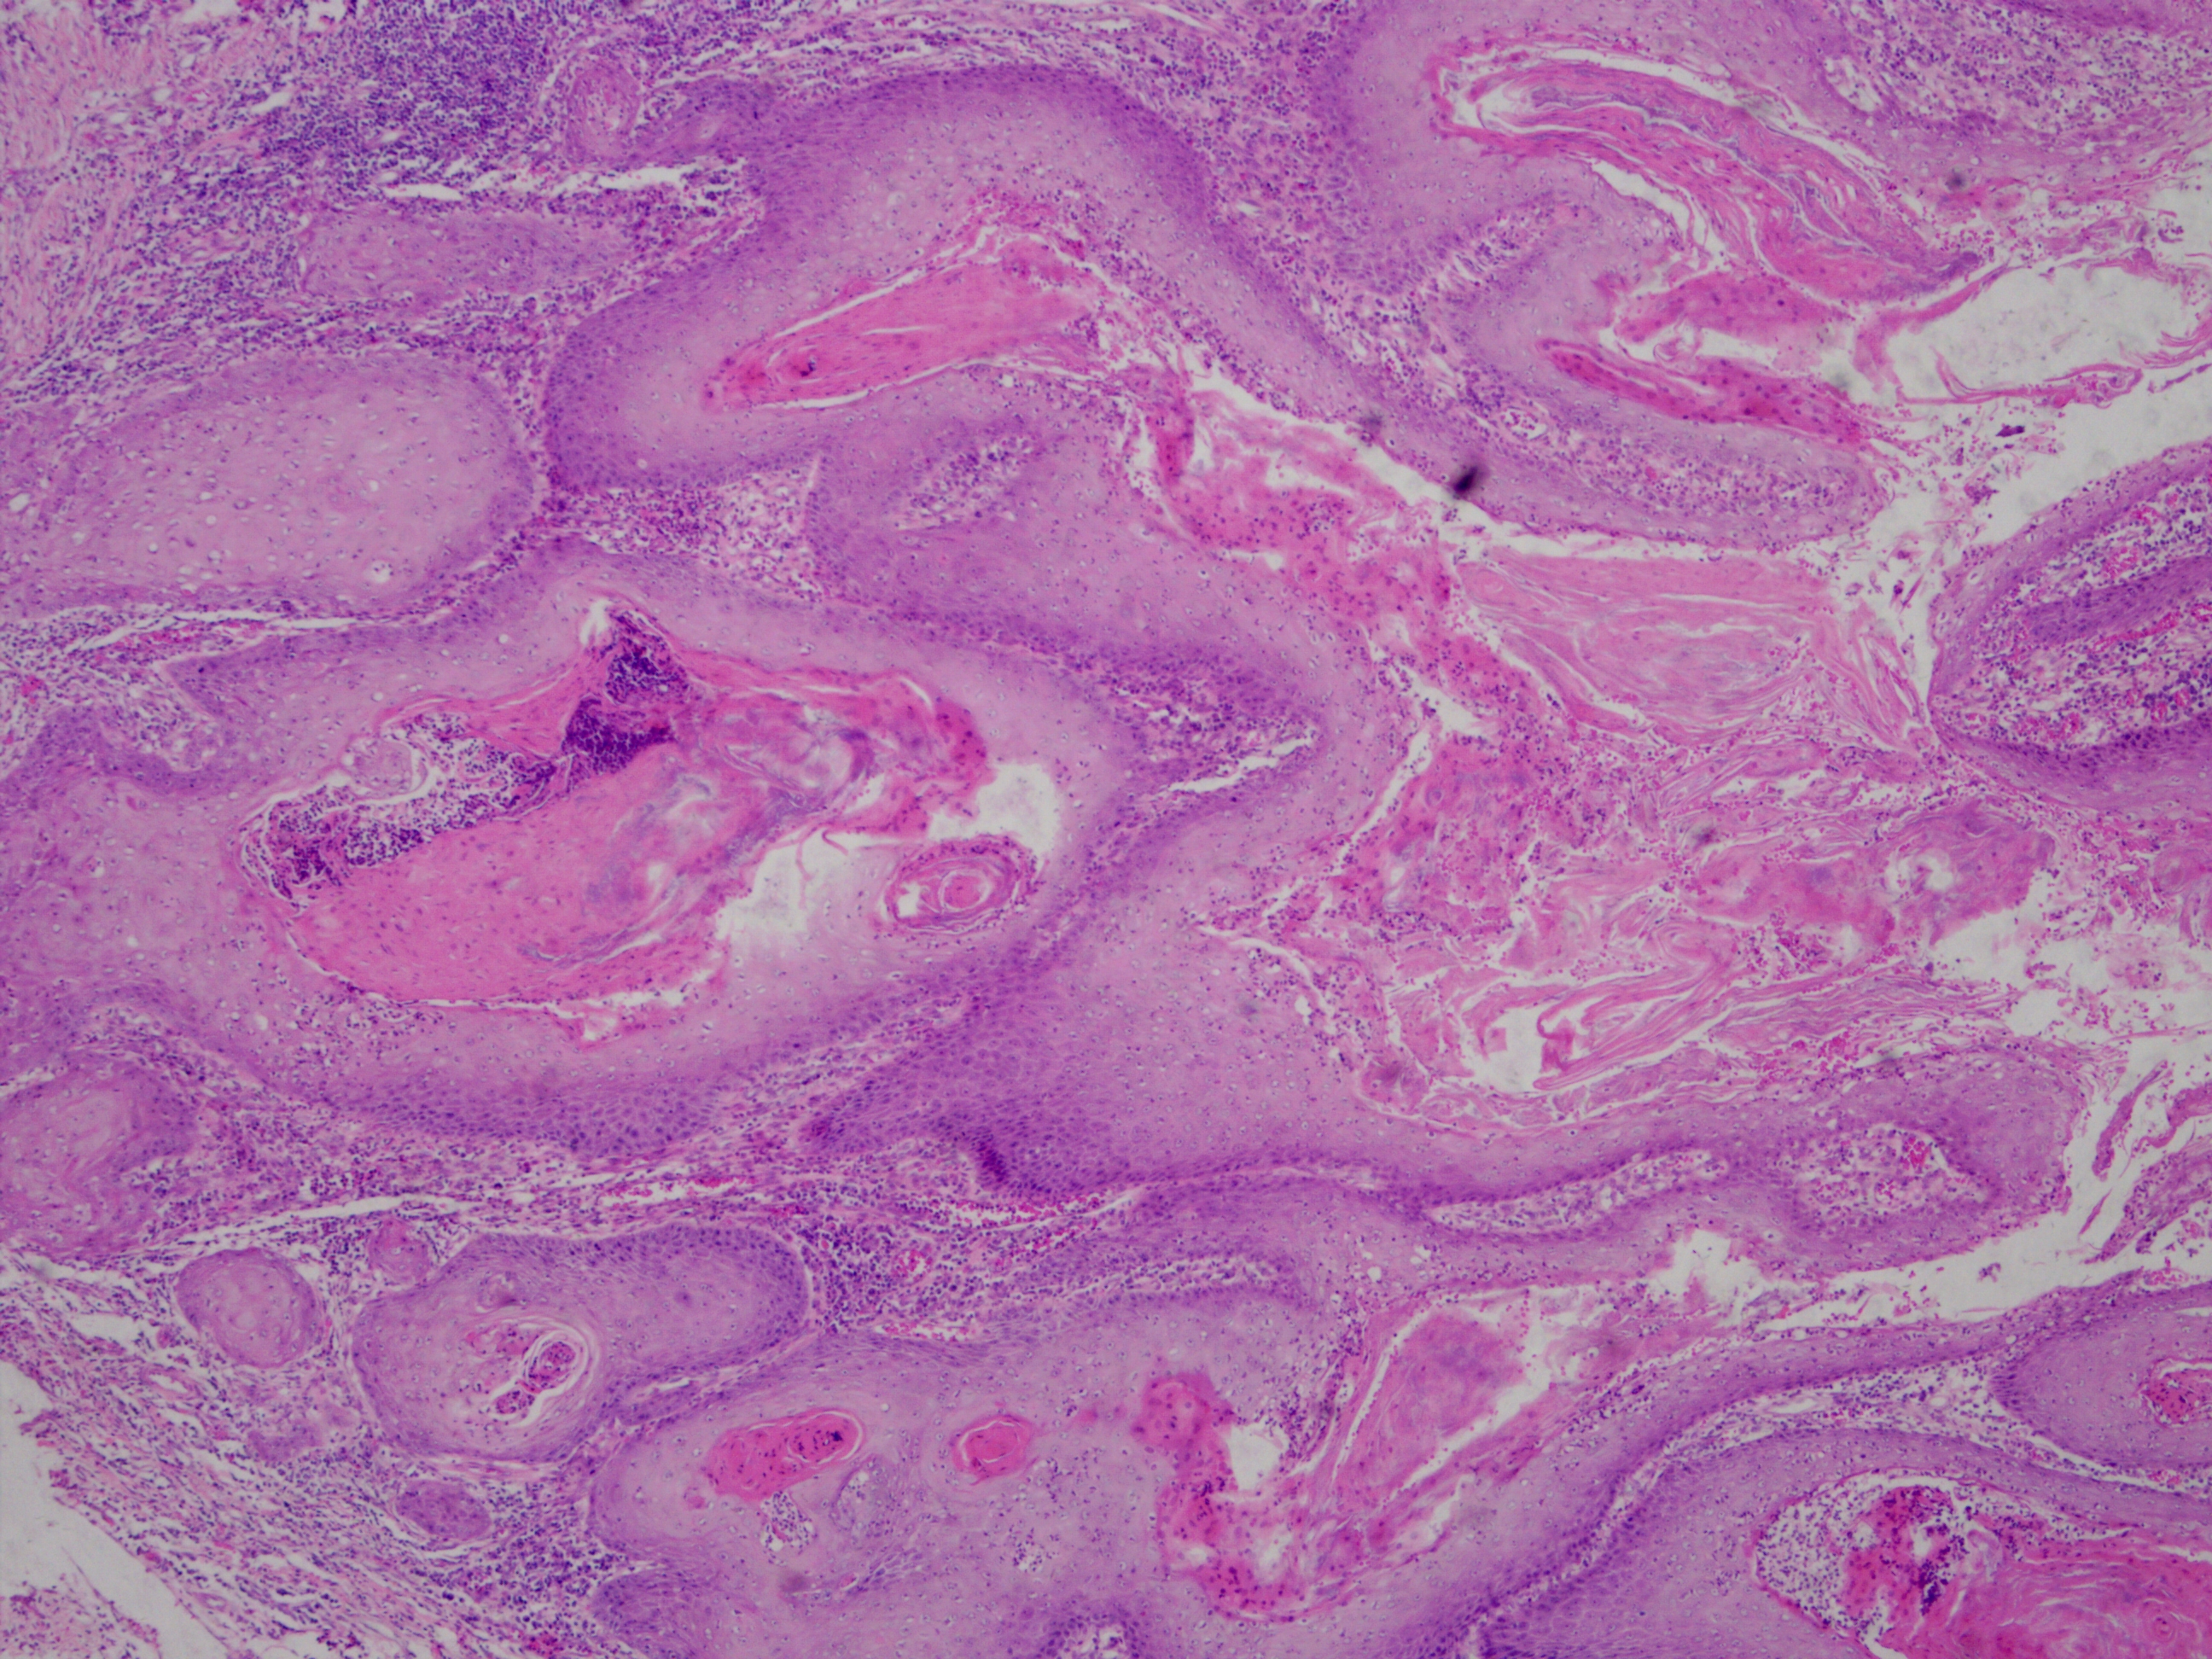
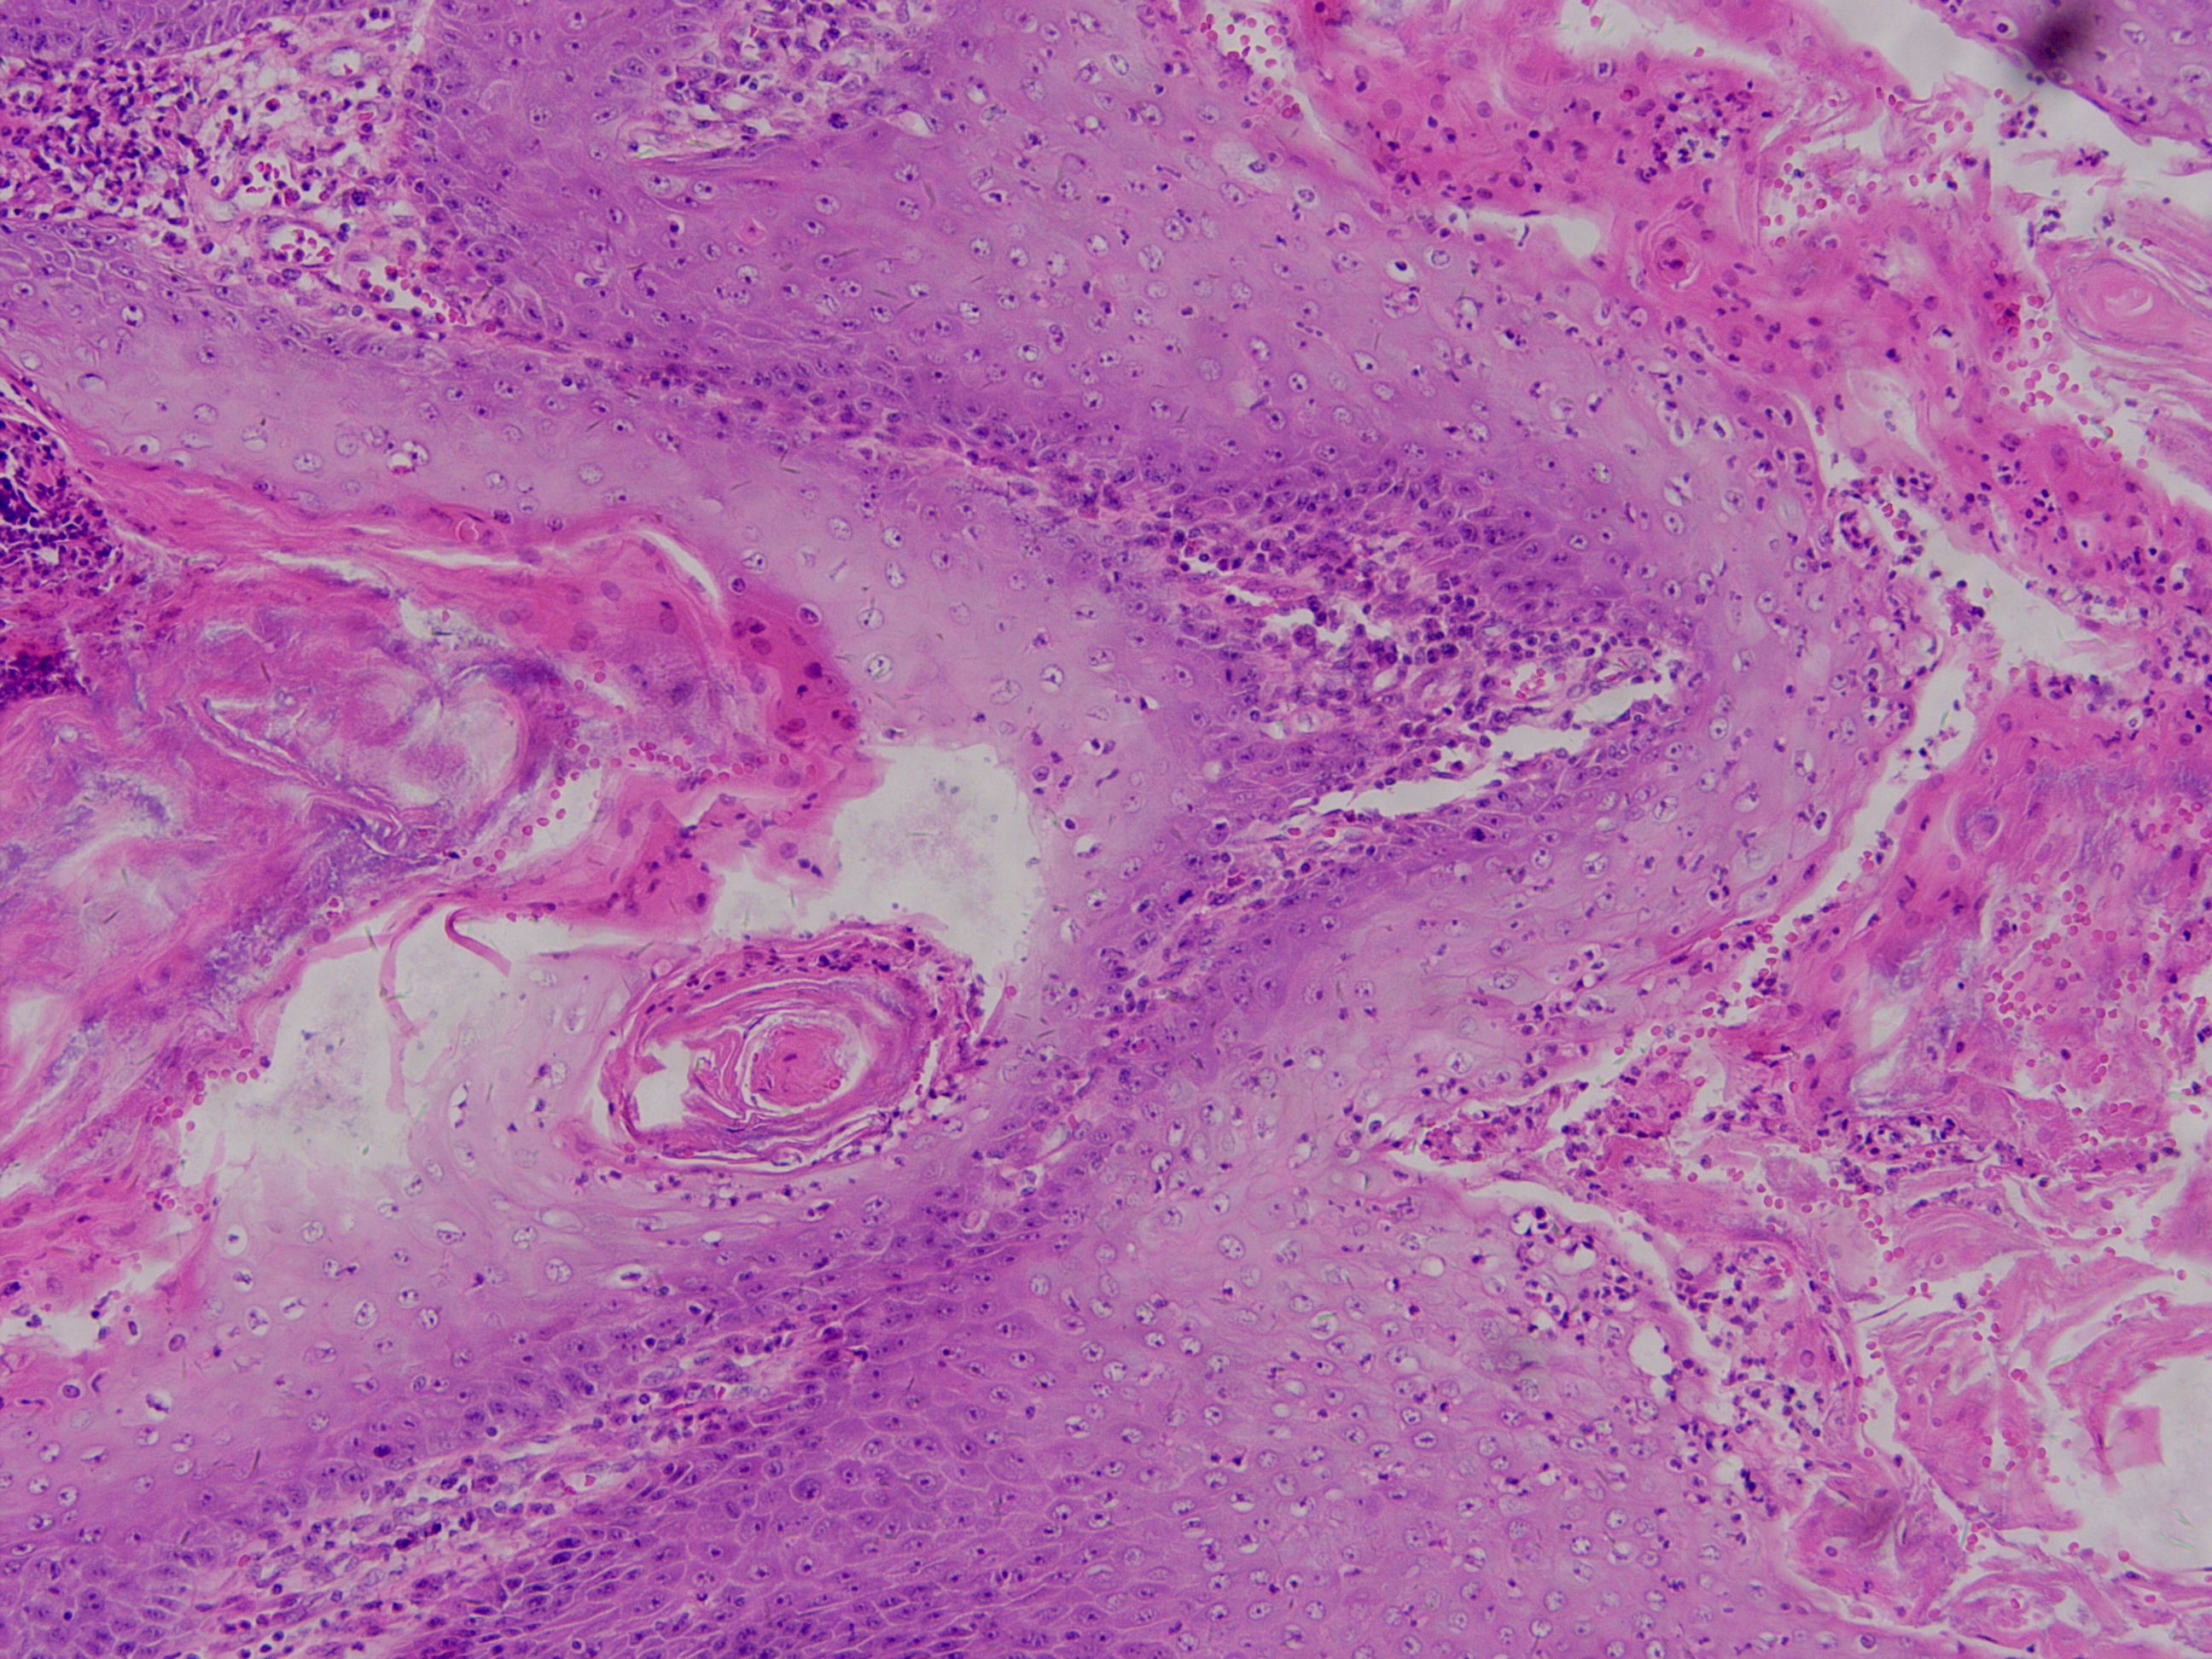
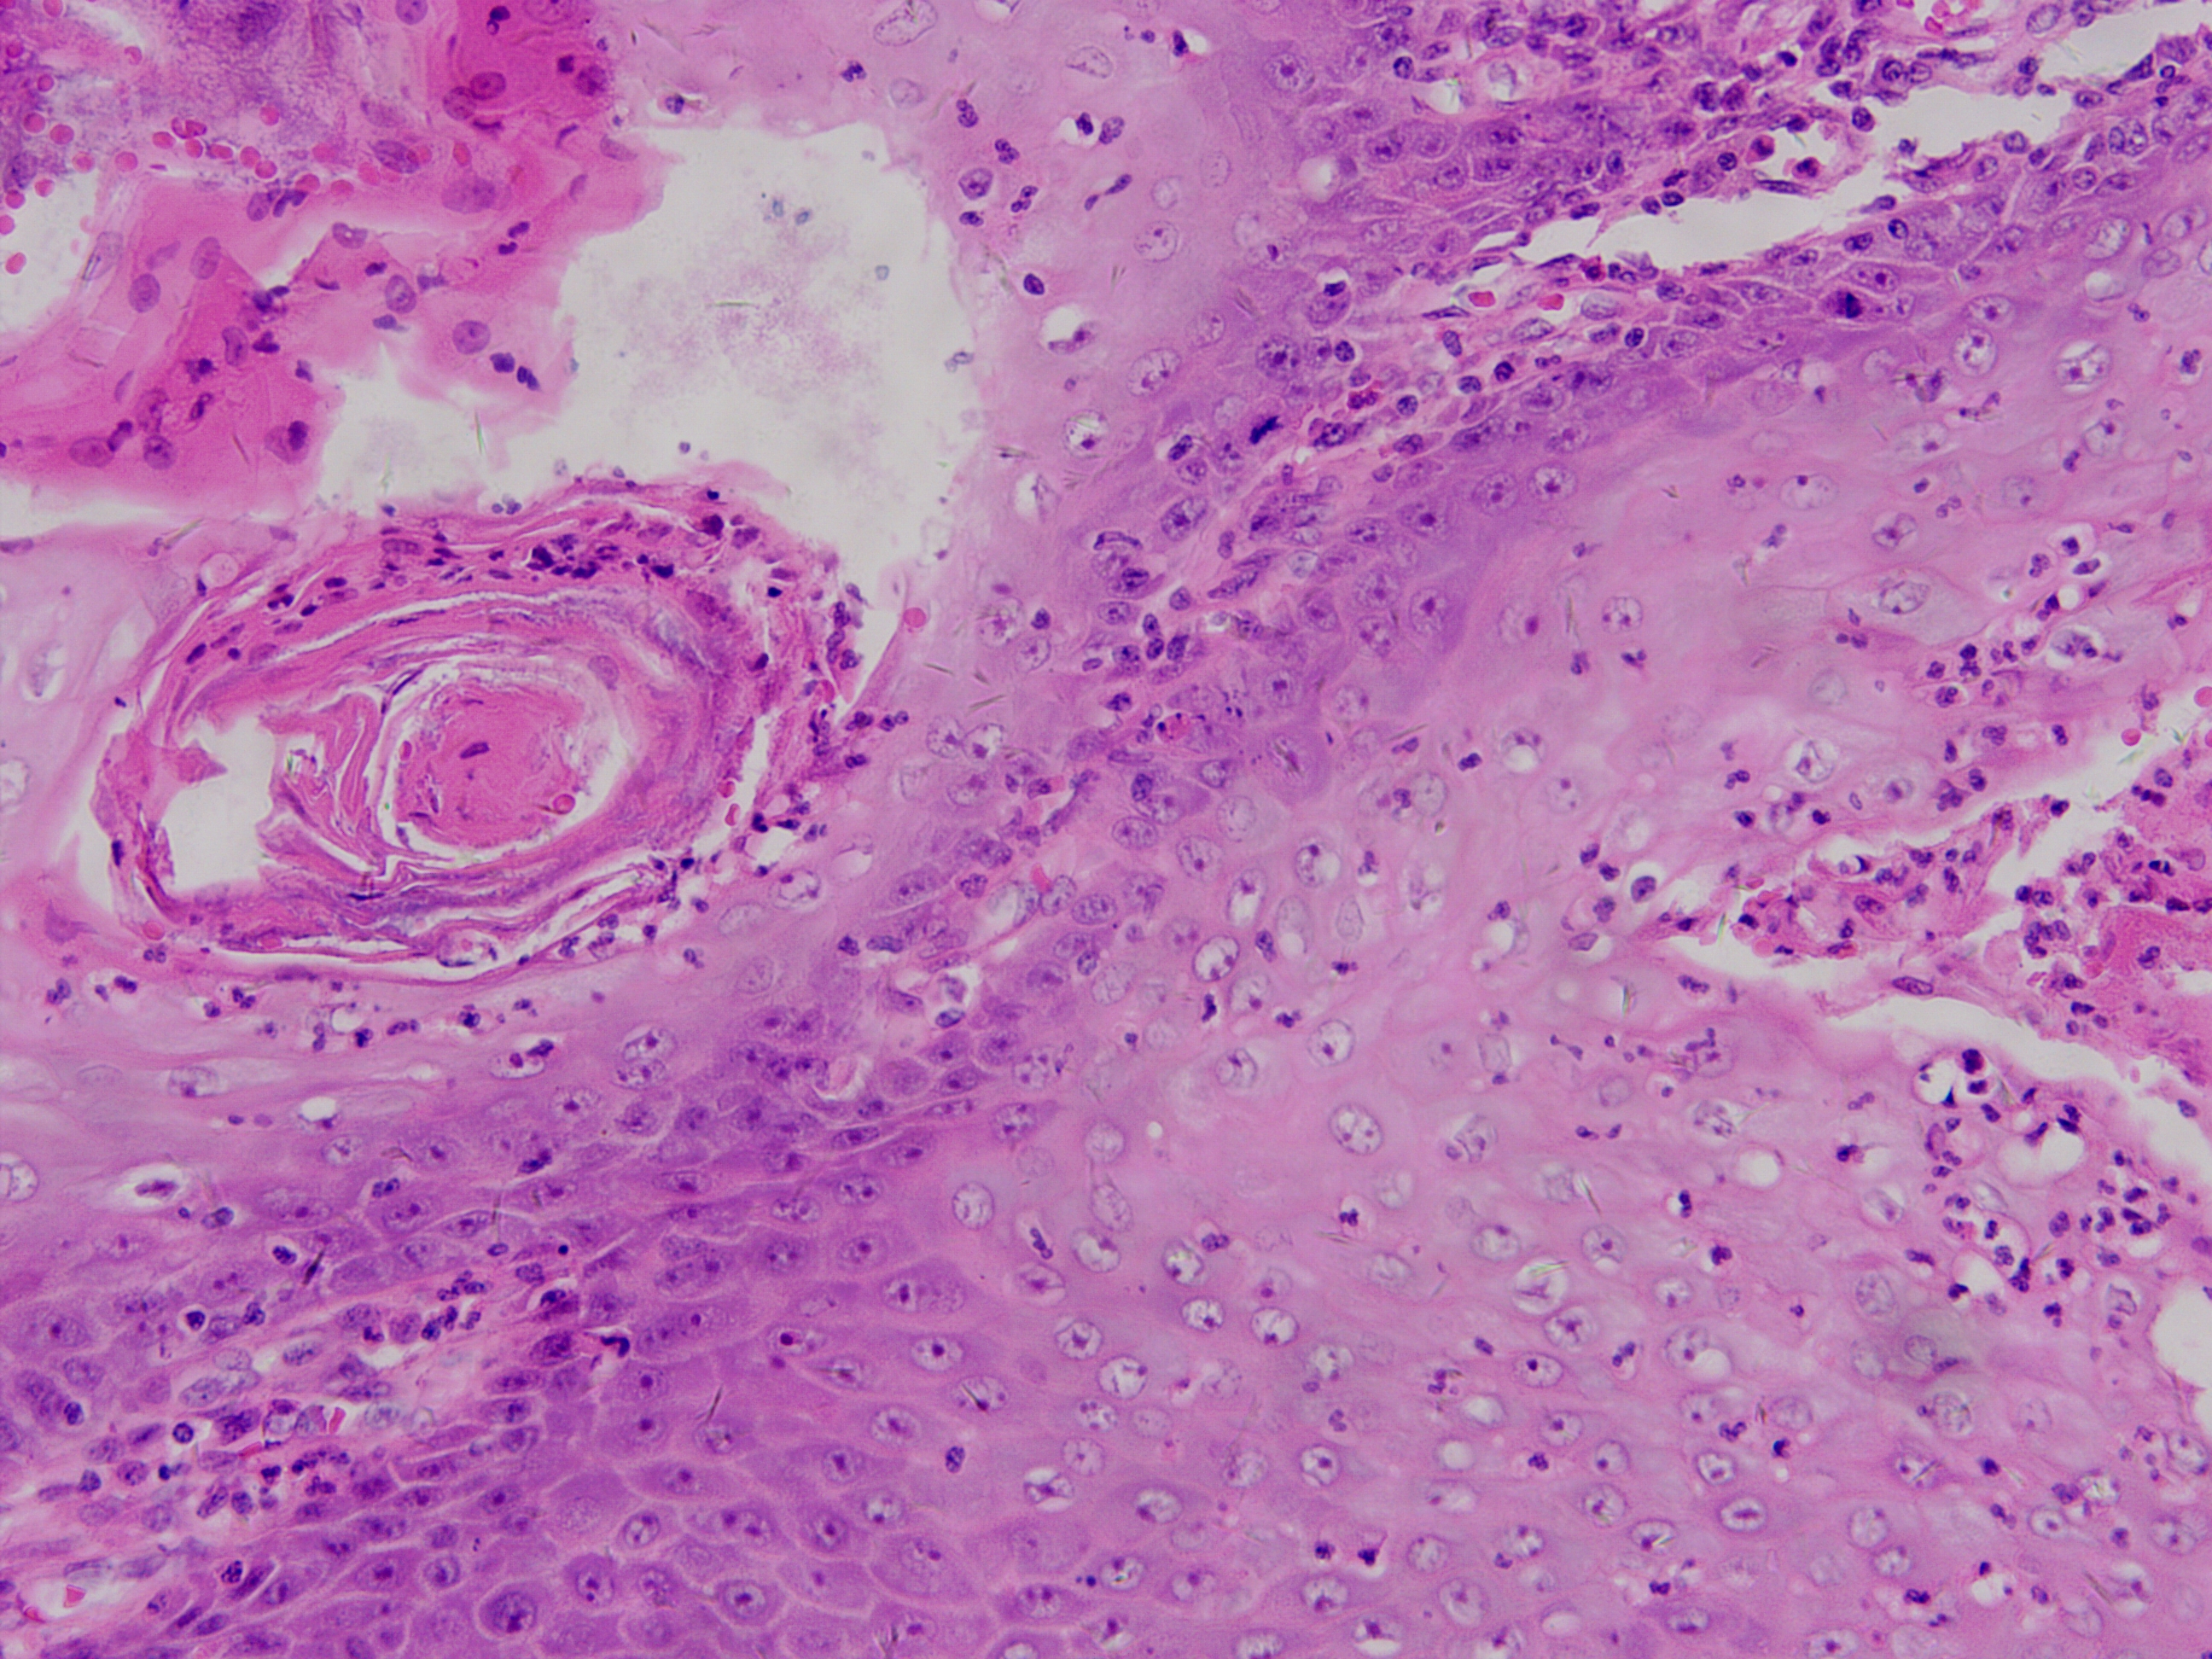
Histology of a lesion of the gingiva or jaw (H&E). The pathologist photographed the core of the tumor at original magnifications of x40, x100 and x200, in that order.
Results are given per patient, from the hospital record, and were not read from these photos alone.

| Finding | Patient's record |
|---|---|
| Diagnosis | squamous cell carcinoma |
| Histologic grade | well differentiated |
| Intravascular tumor emboli | not recorded |
| Perineural invasion (PNI) | not recorded |
| Metastasis to head and neck lymph nodes | not recorded |
| Resection margin | clear of tumor |